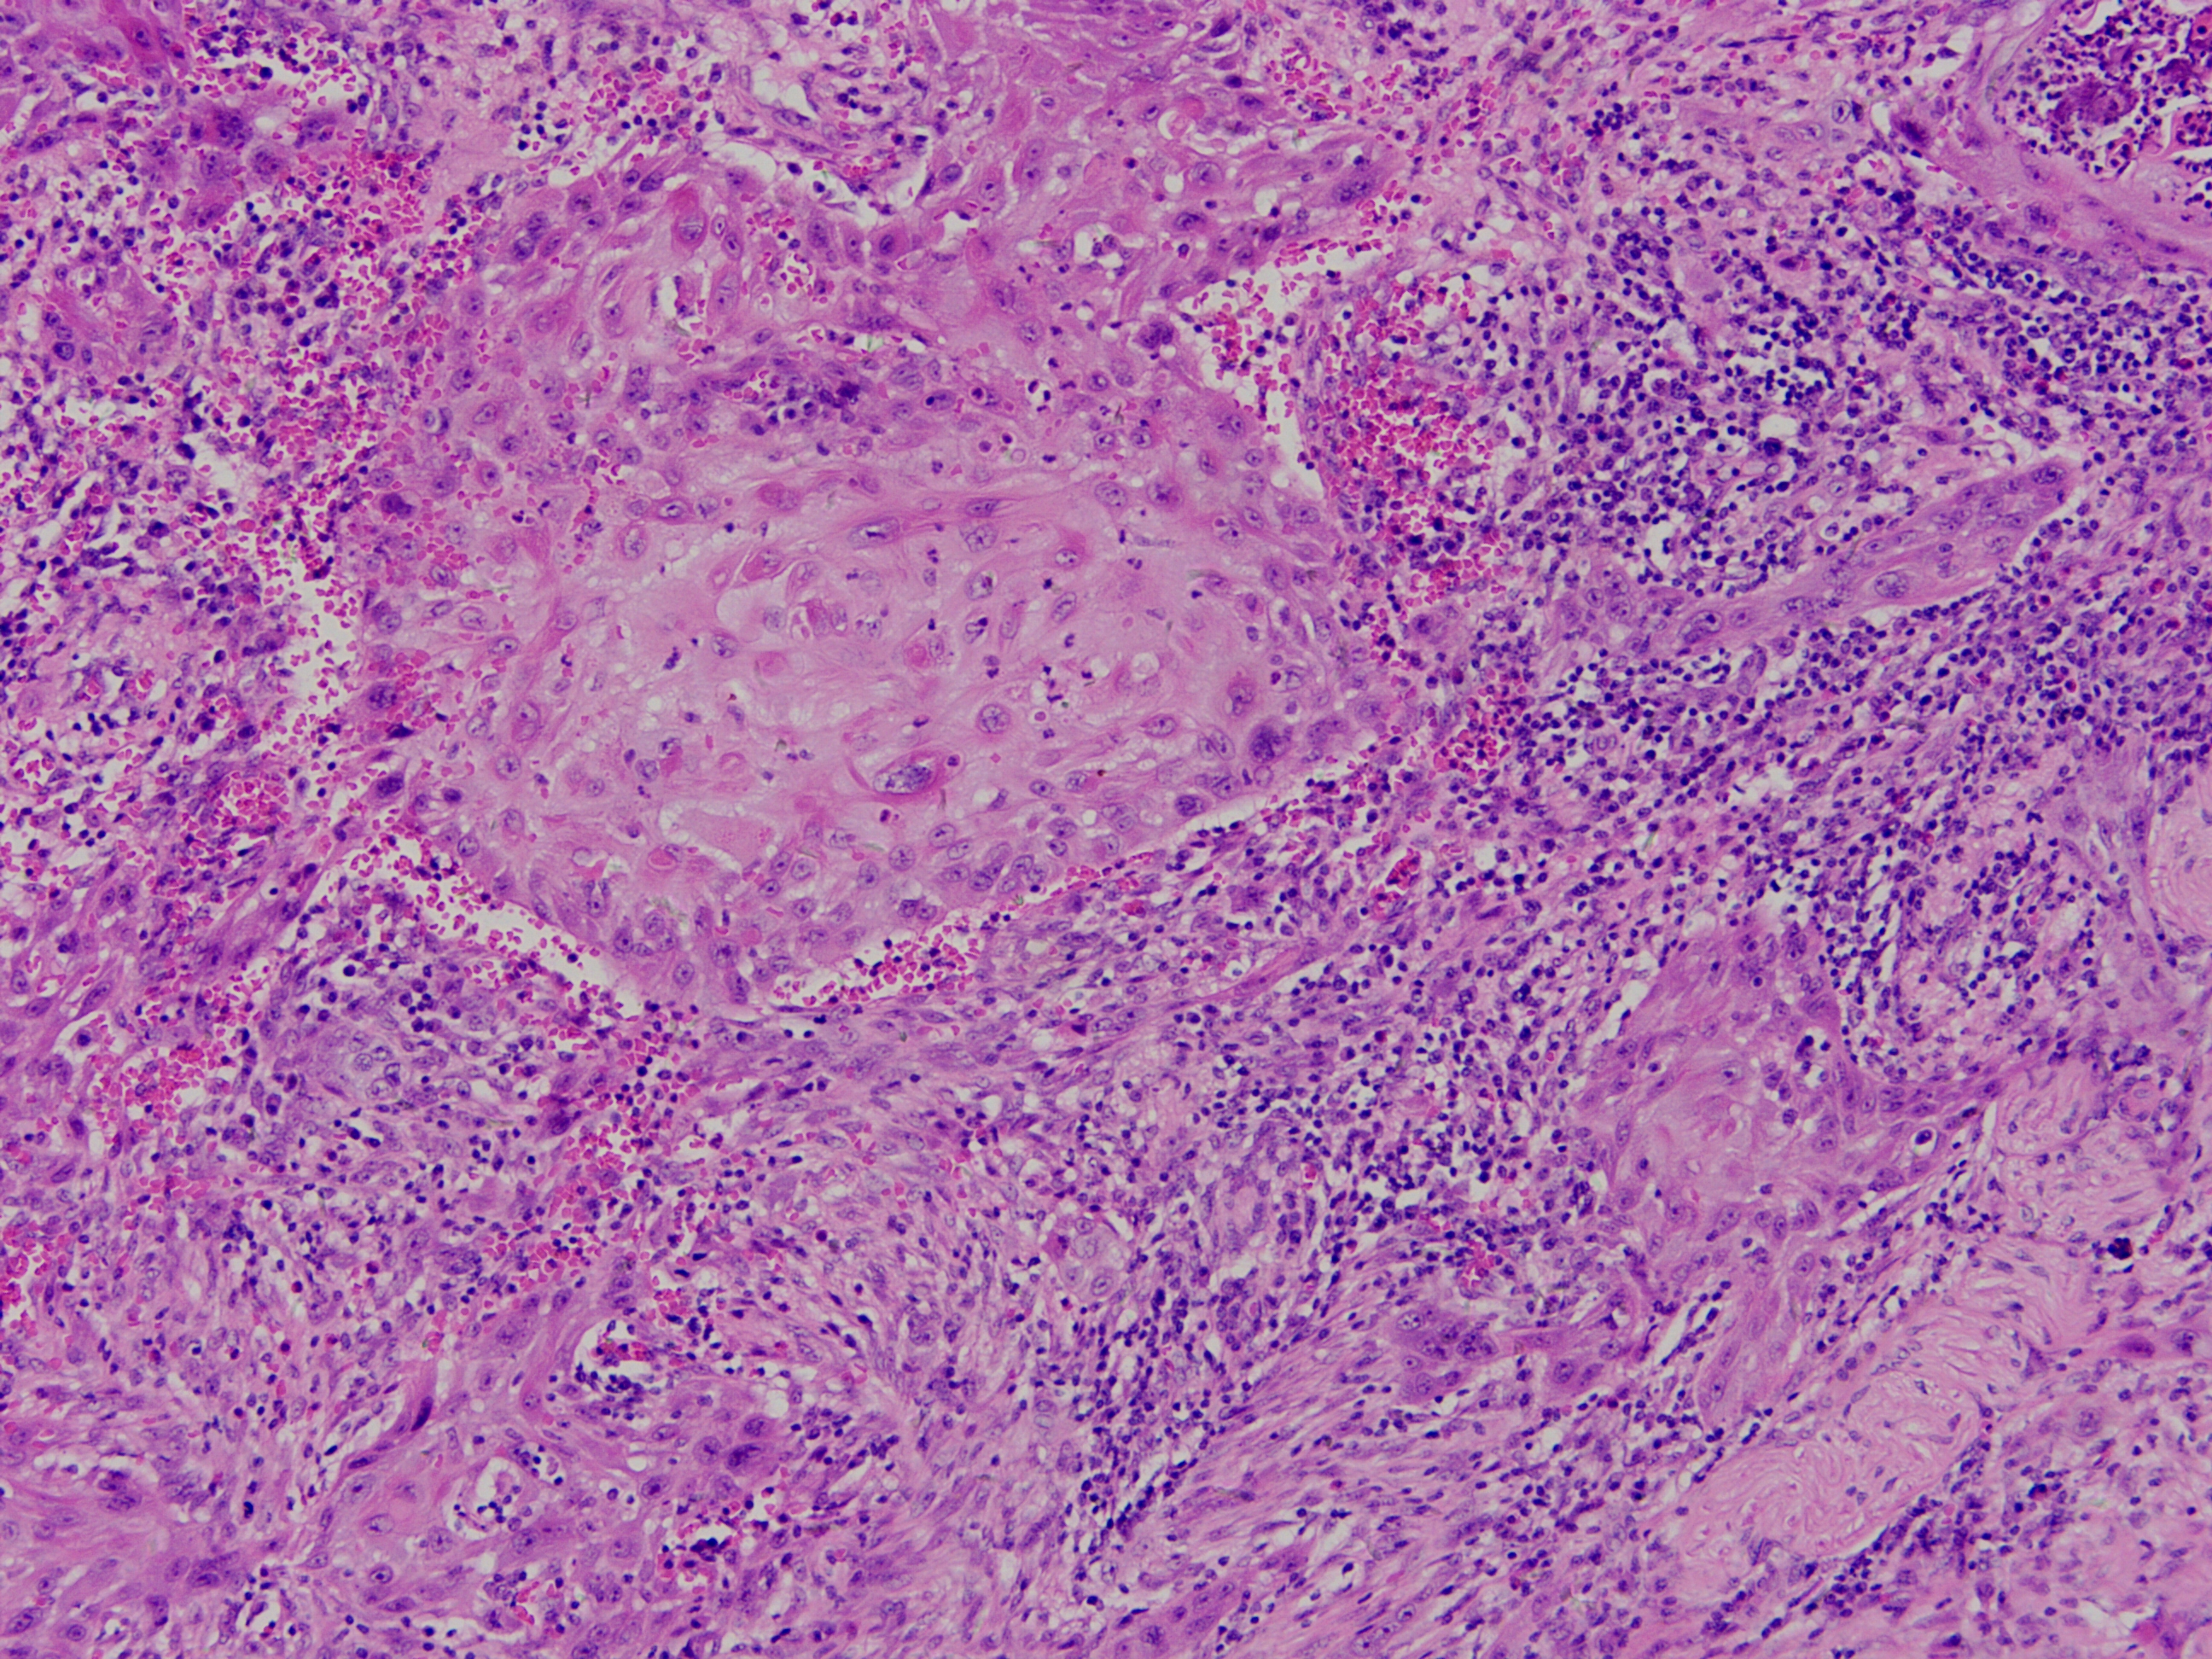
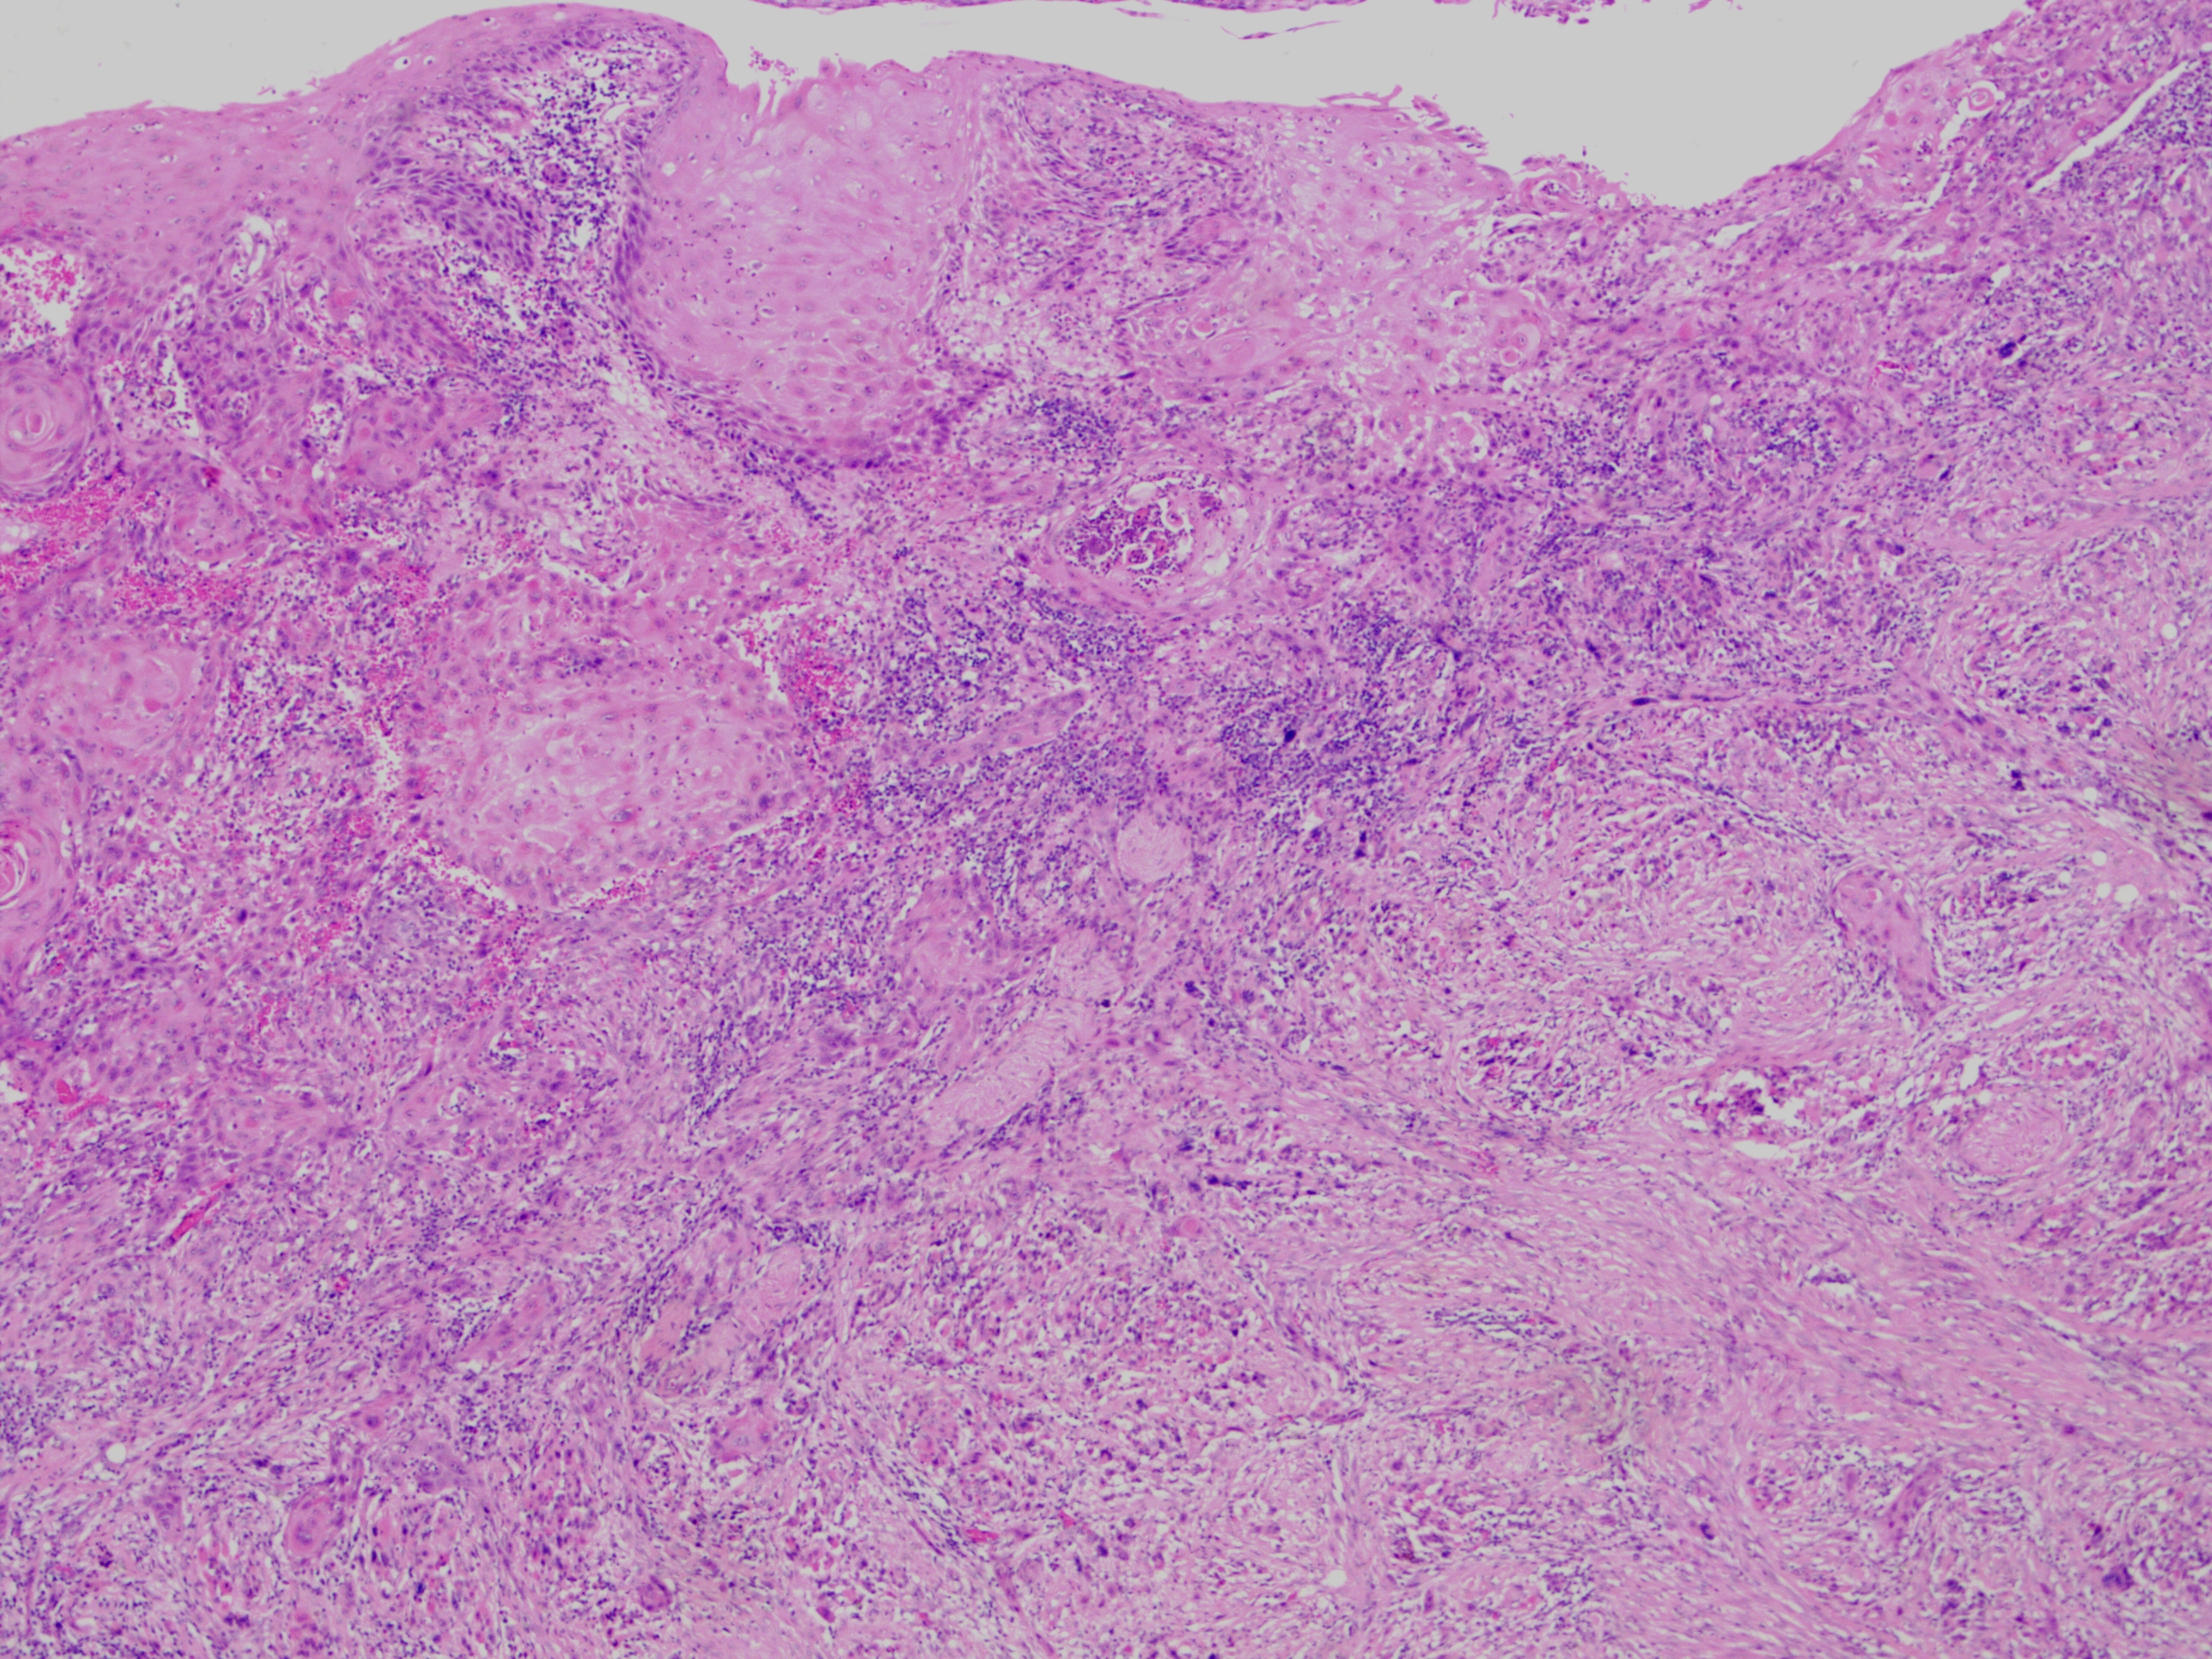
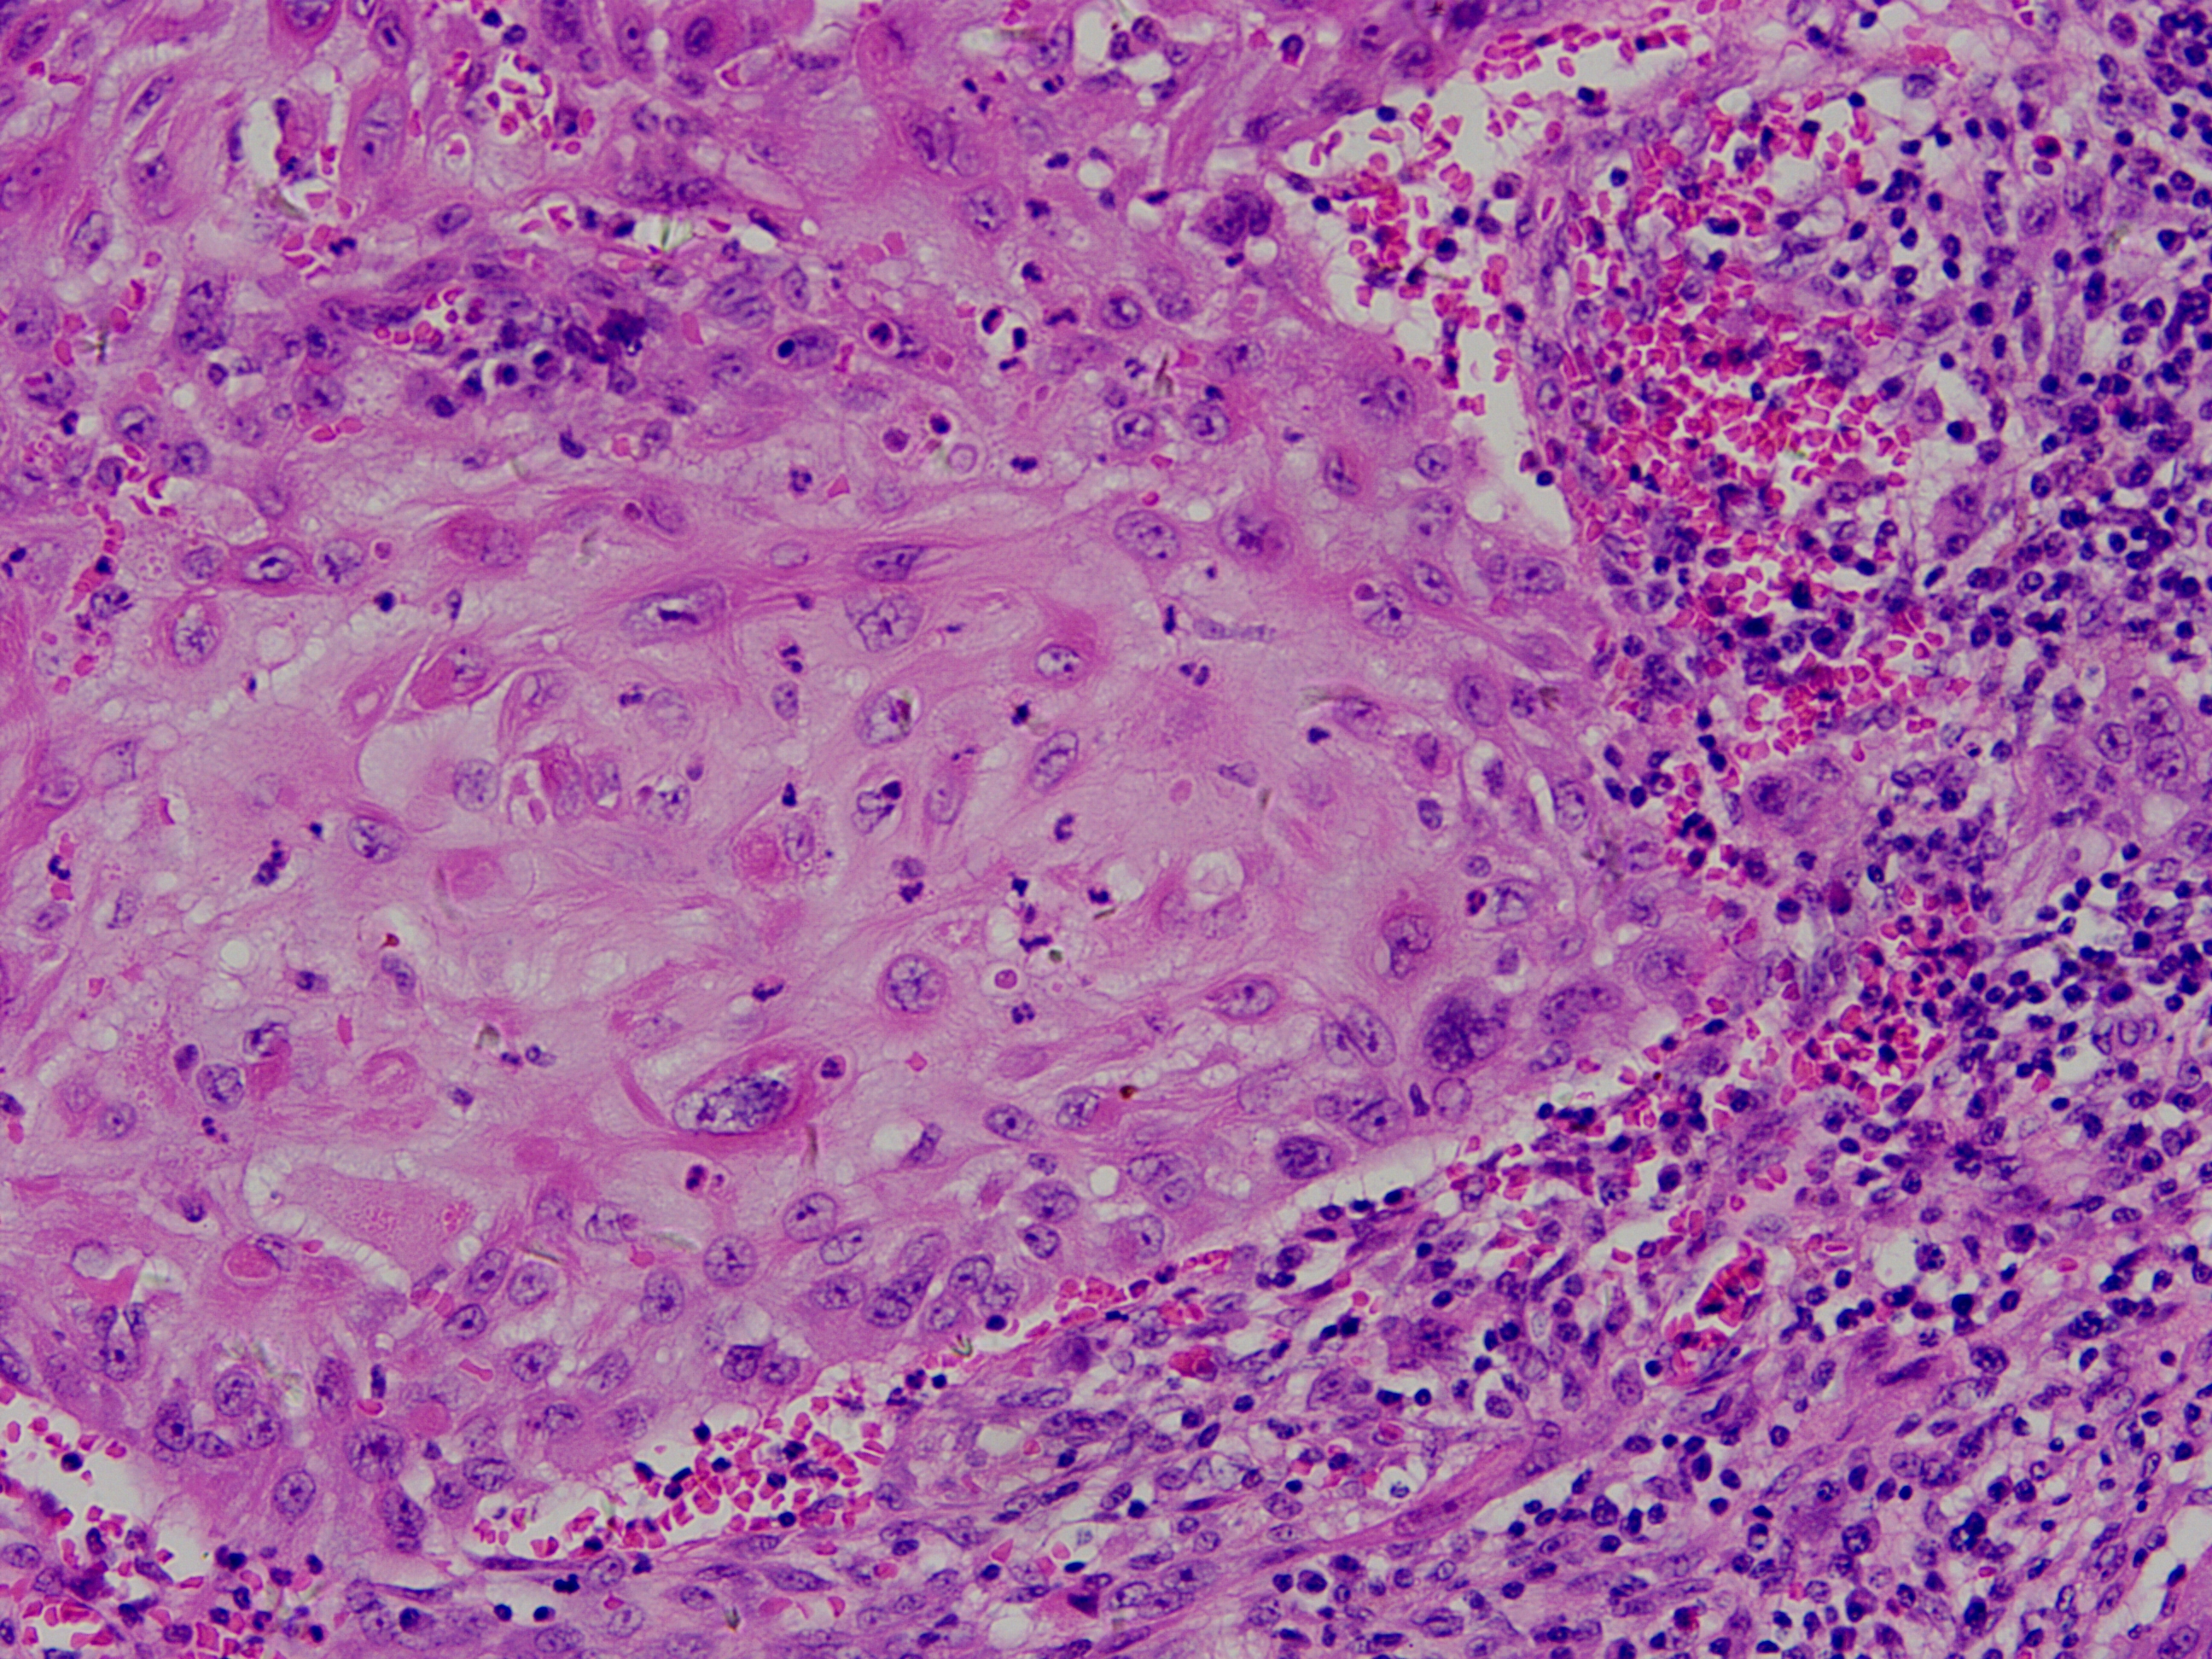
Formalin-fixed, paraffin-embedded tissue from the tongue, stained with H&E; three microscope photos from the tumor core at ×100, ×40 and ×200, in that order.
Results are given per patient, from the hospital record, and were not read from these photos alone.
Diagnosis: squamous cell carcinoma
Differentiation: moderately differentiated
Vascular invasion: not noted
Perineural invasion (PNI): not noted
Metastasis to head and neck lymph nodes: not noted
Resection margin: negative